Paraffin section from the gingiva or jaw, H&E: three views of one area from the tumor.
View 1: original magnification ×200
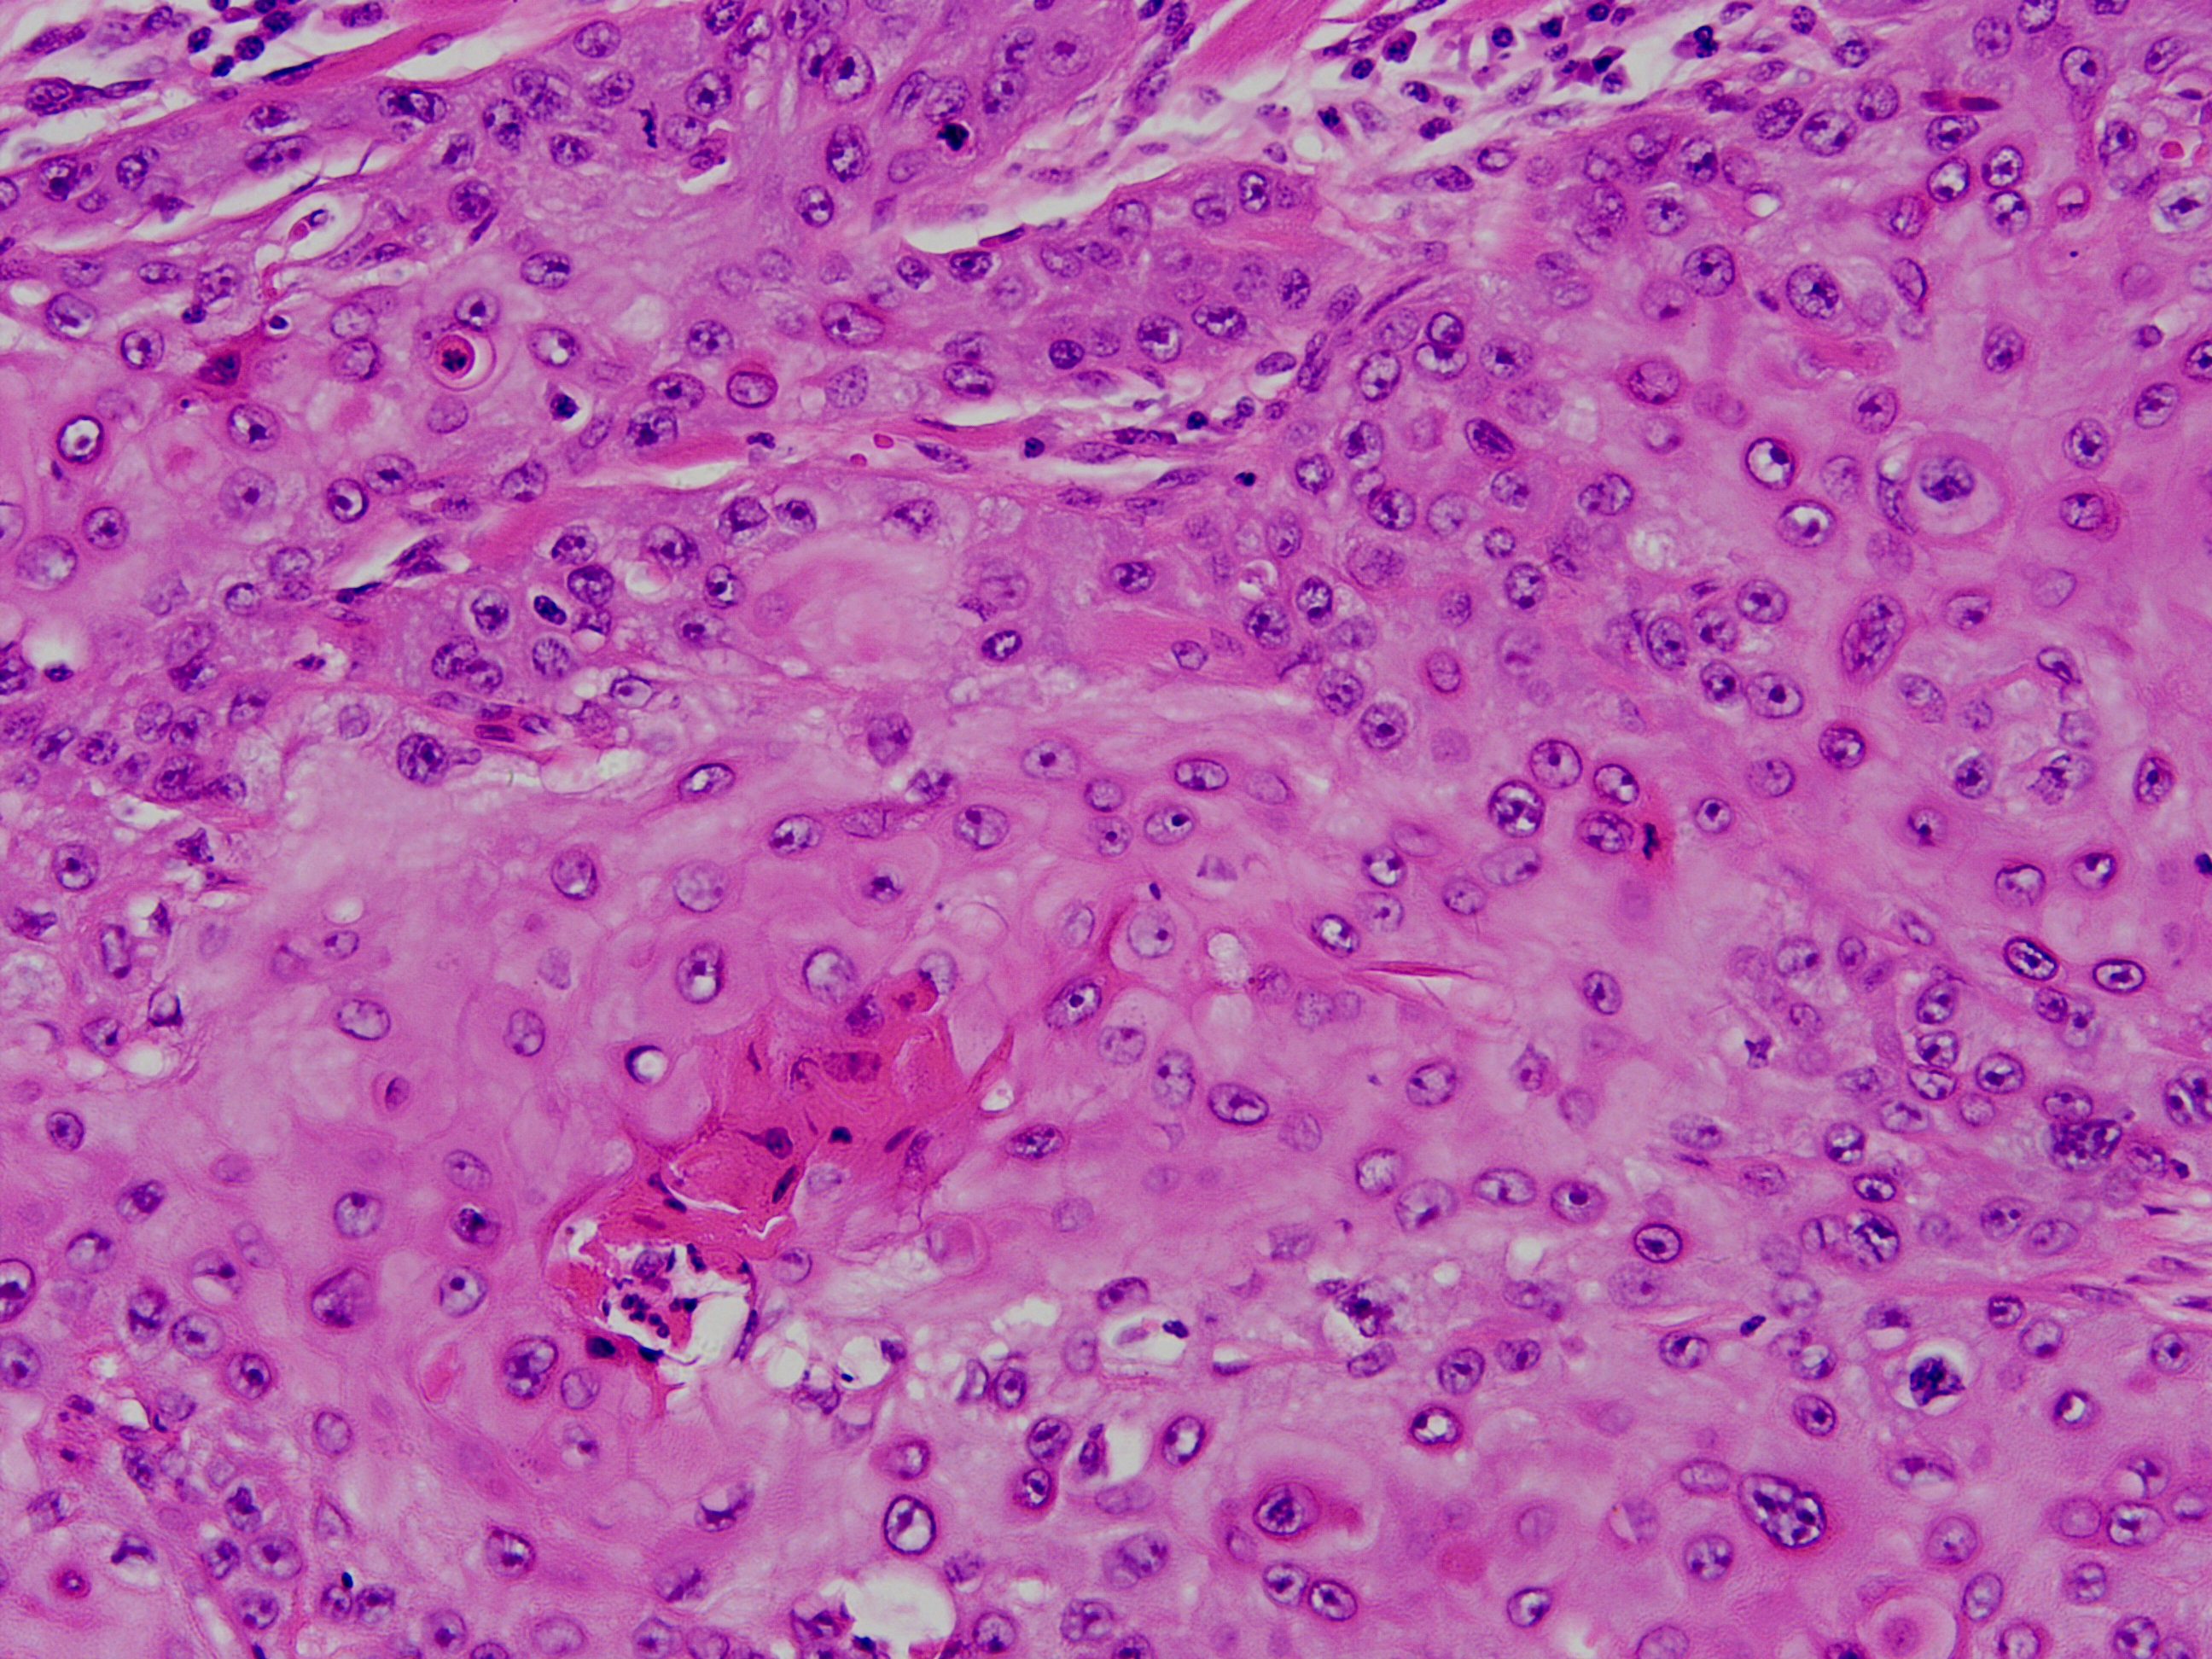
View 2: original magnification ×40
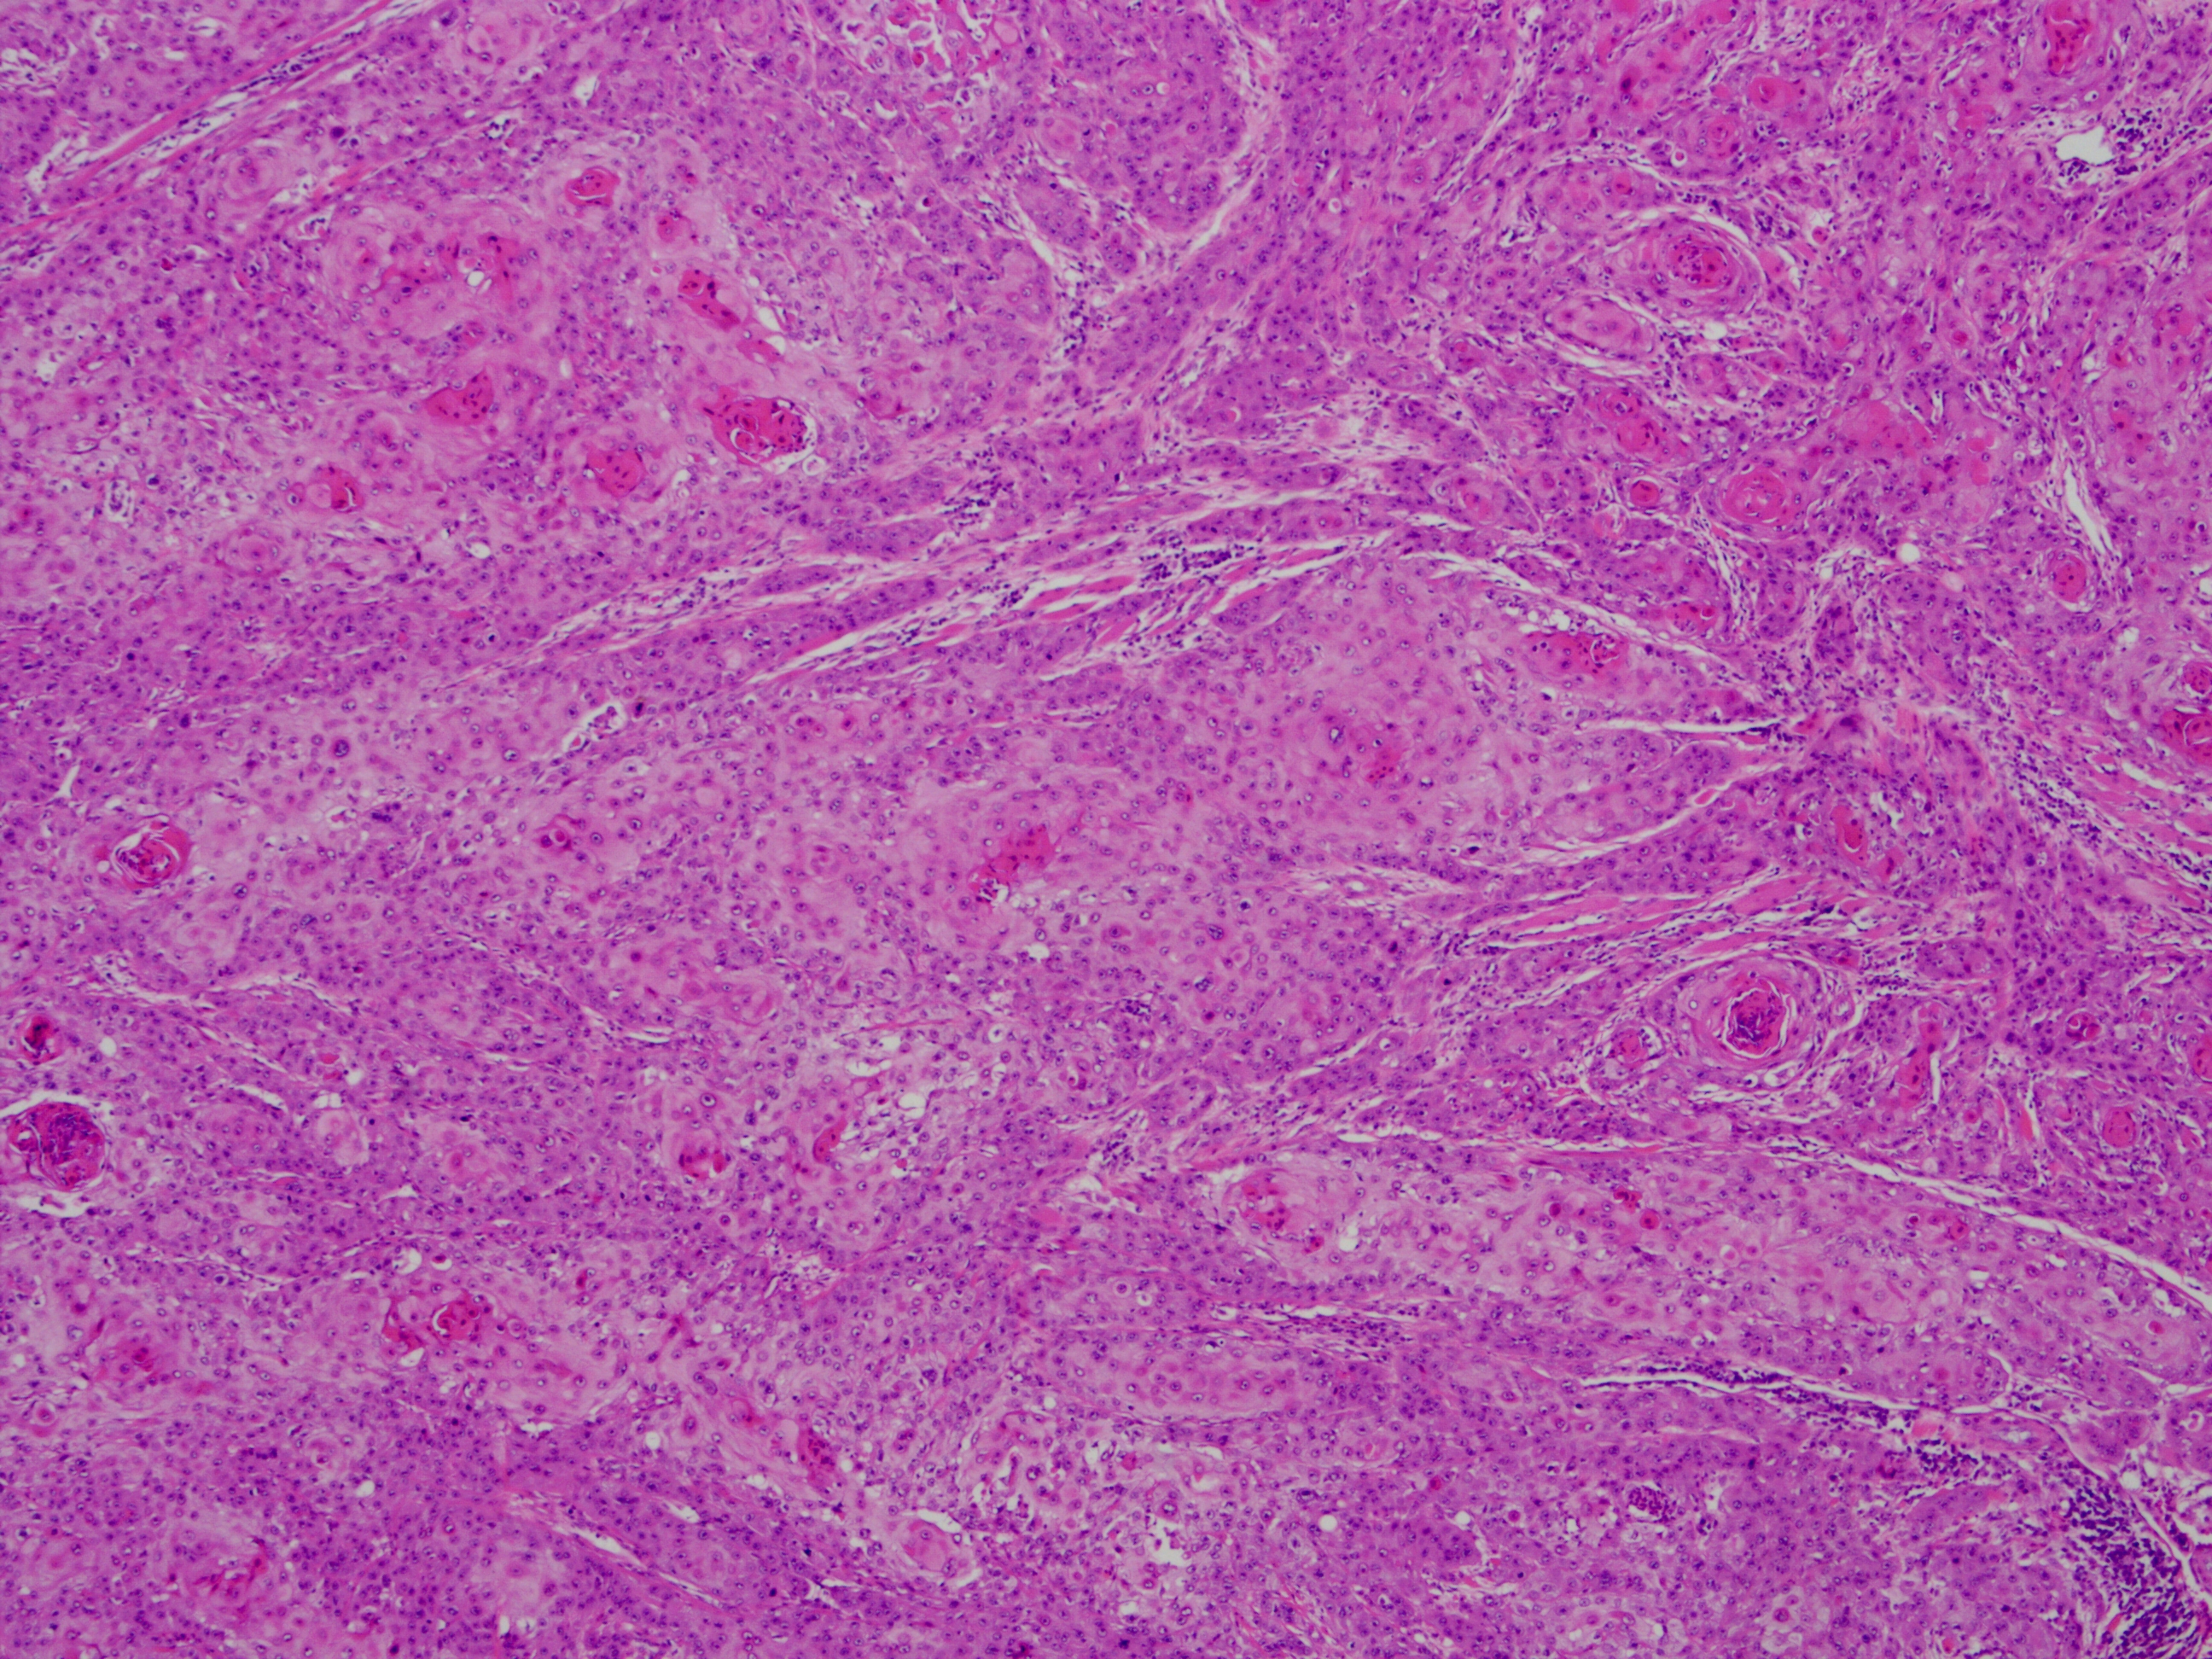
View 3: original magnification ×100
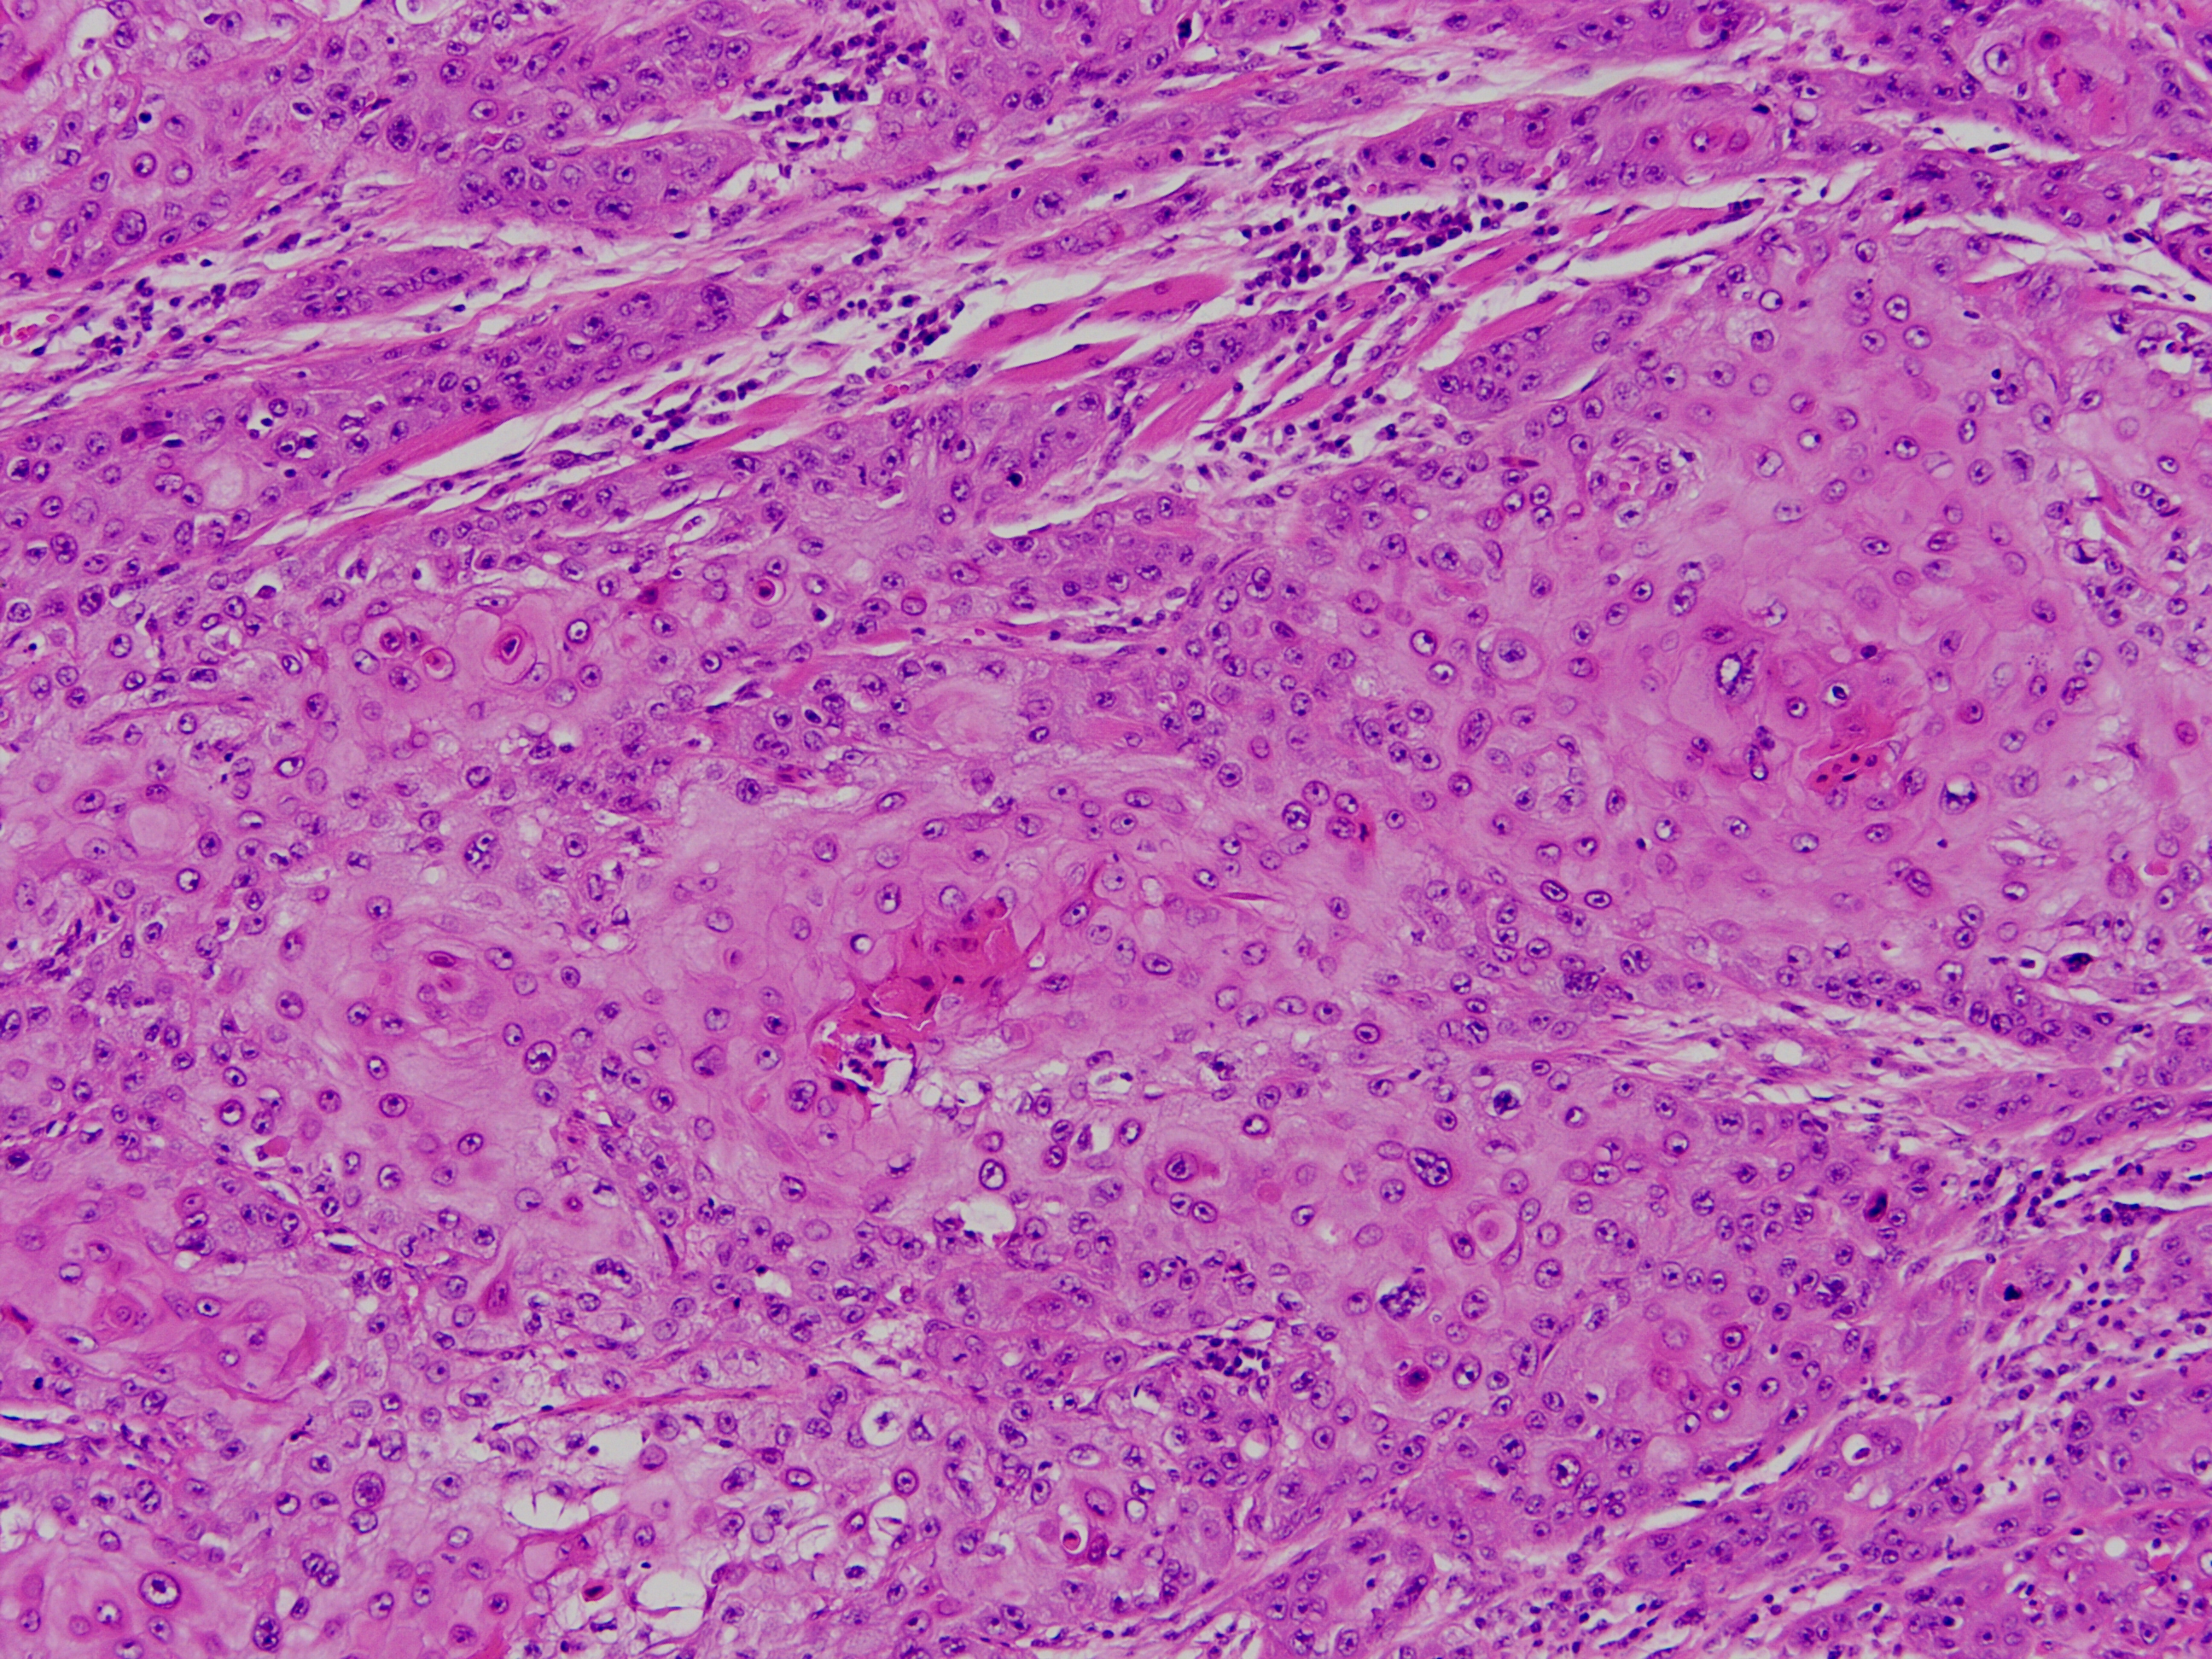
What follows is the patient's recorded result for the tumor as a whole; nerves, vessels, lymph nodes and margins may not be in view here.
{
  "diagnosis": "oral squamous cell carcinoma",
  "differentiation": "moderately differentiated",
  "recorded_in_chart": {
    "perineural_invasion": false,
    "vascular_invasion": false,
    "lymph_node_metastasis": true,
    "resection_margin": "positive"
  }
}